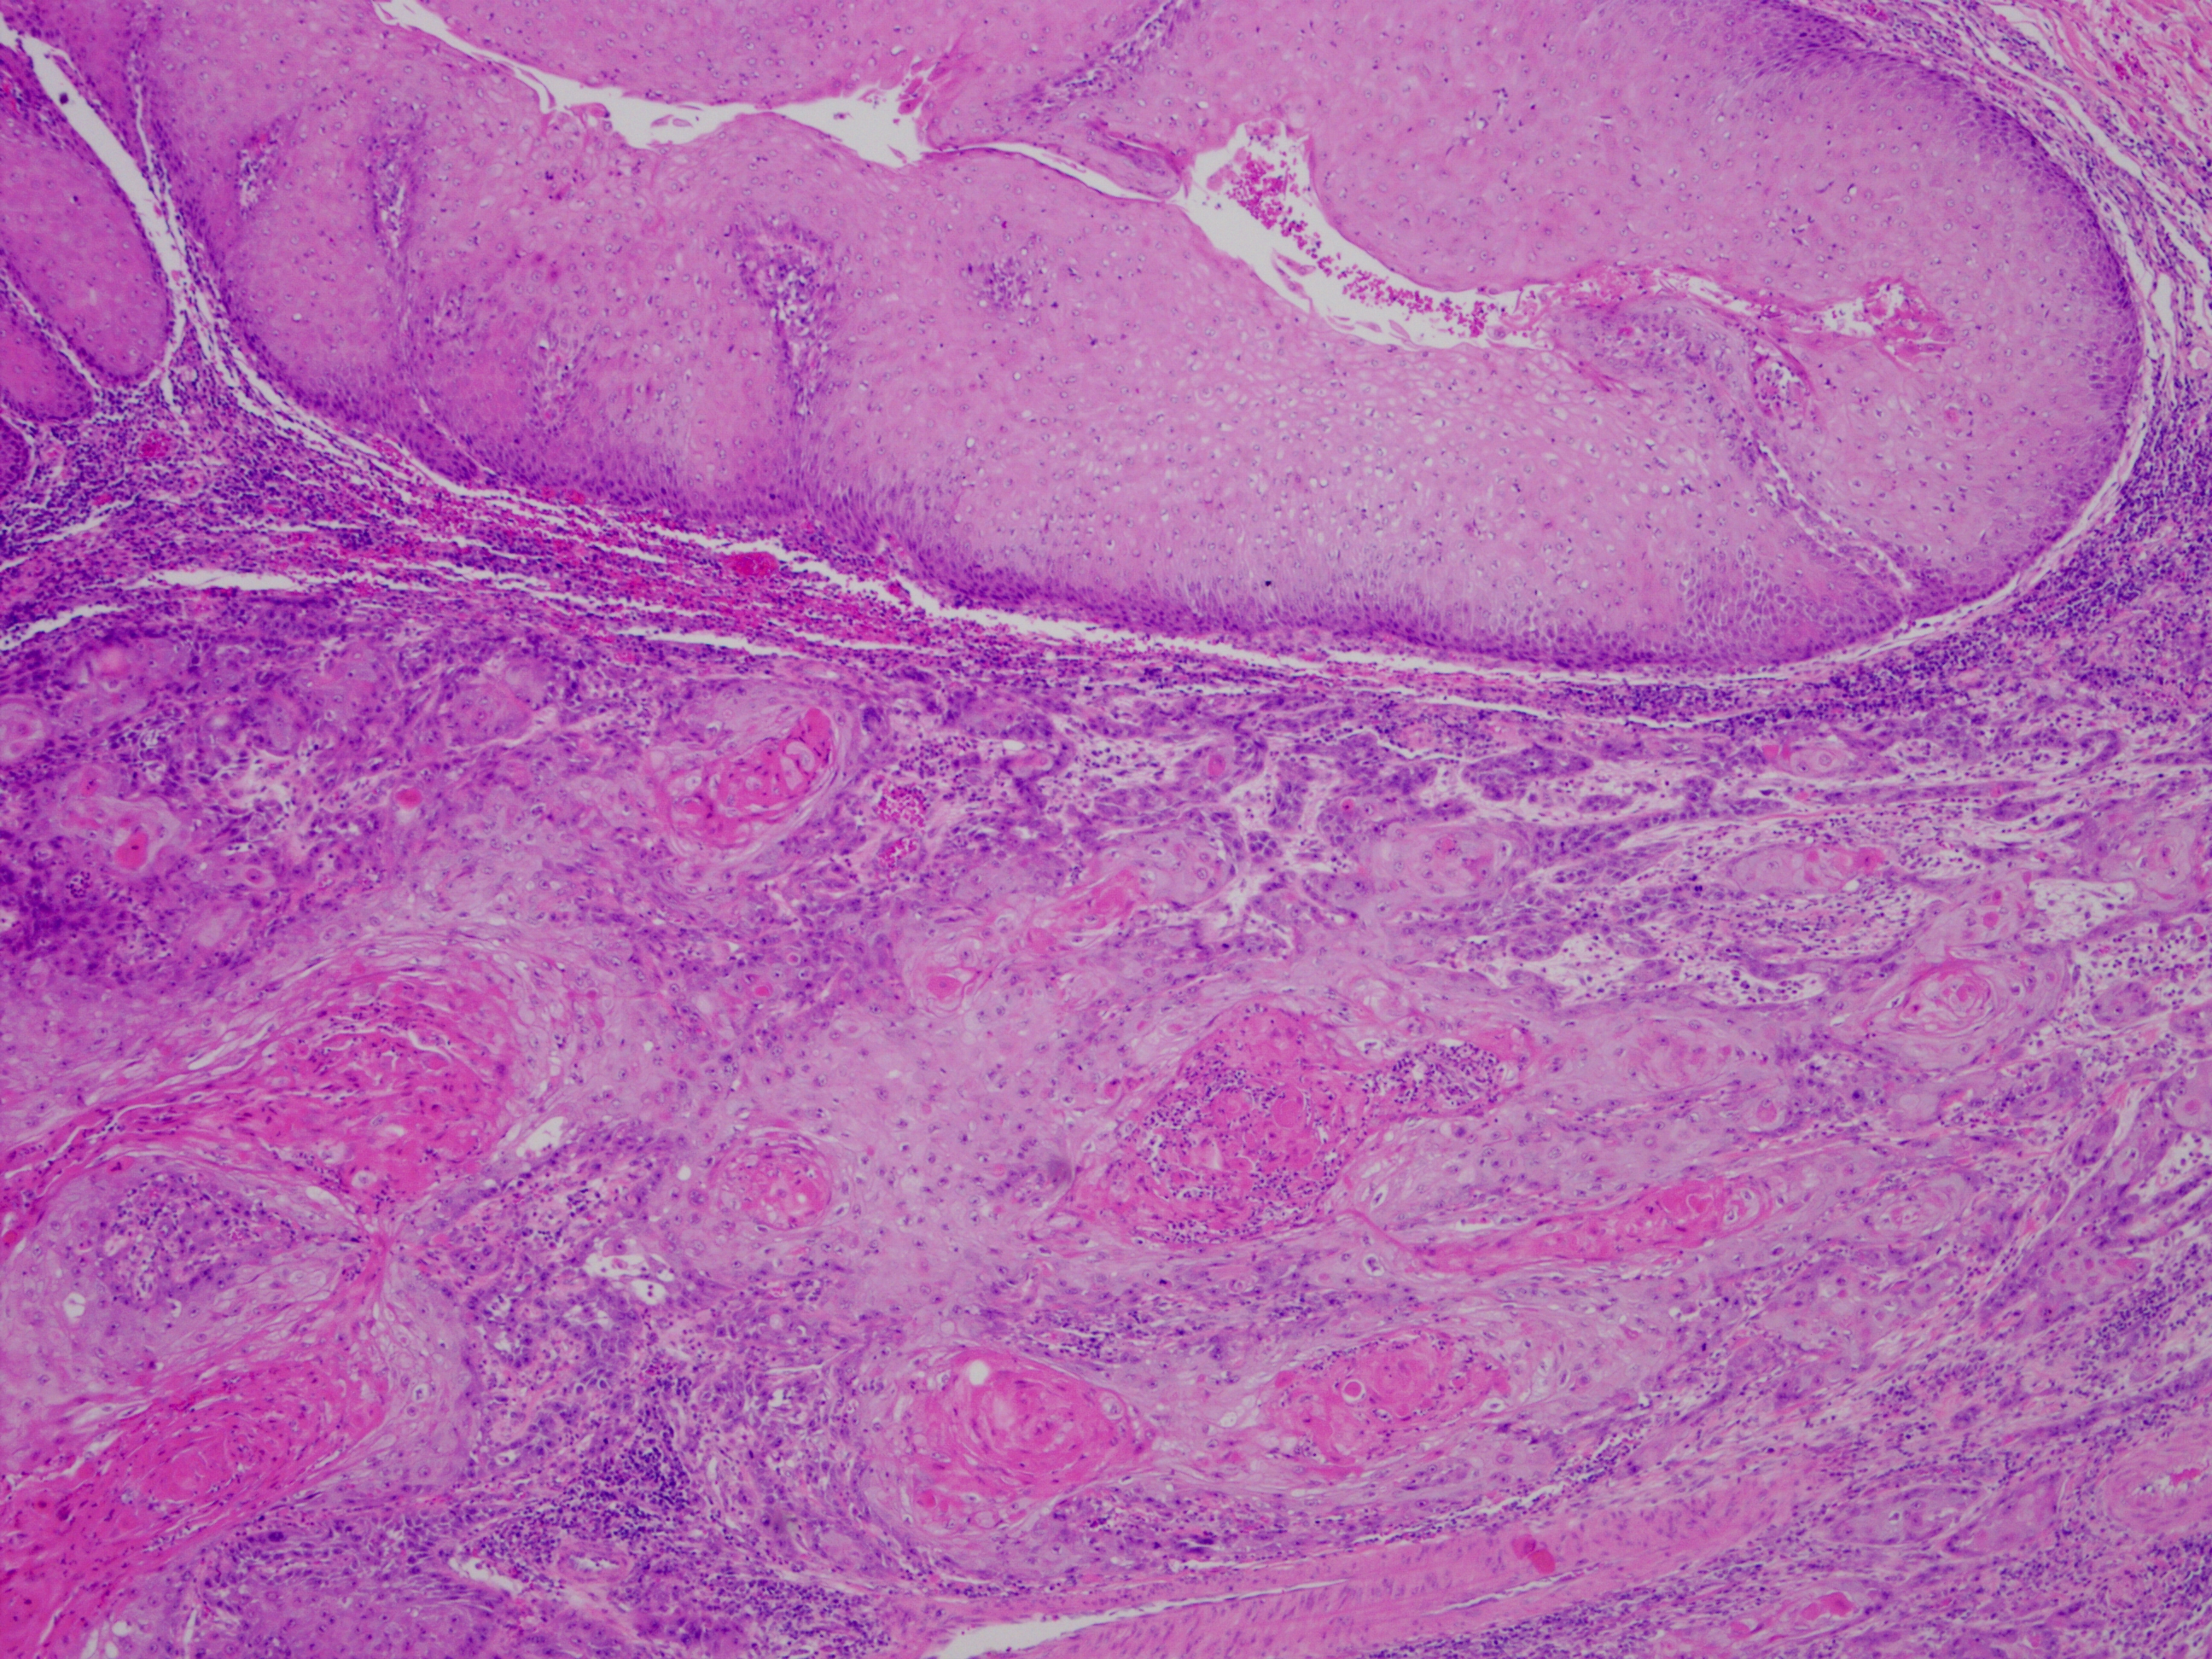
Above: original magnification ×40.
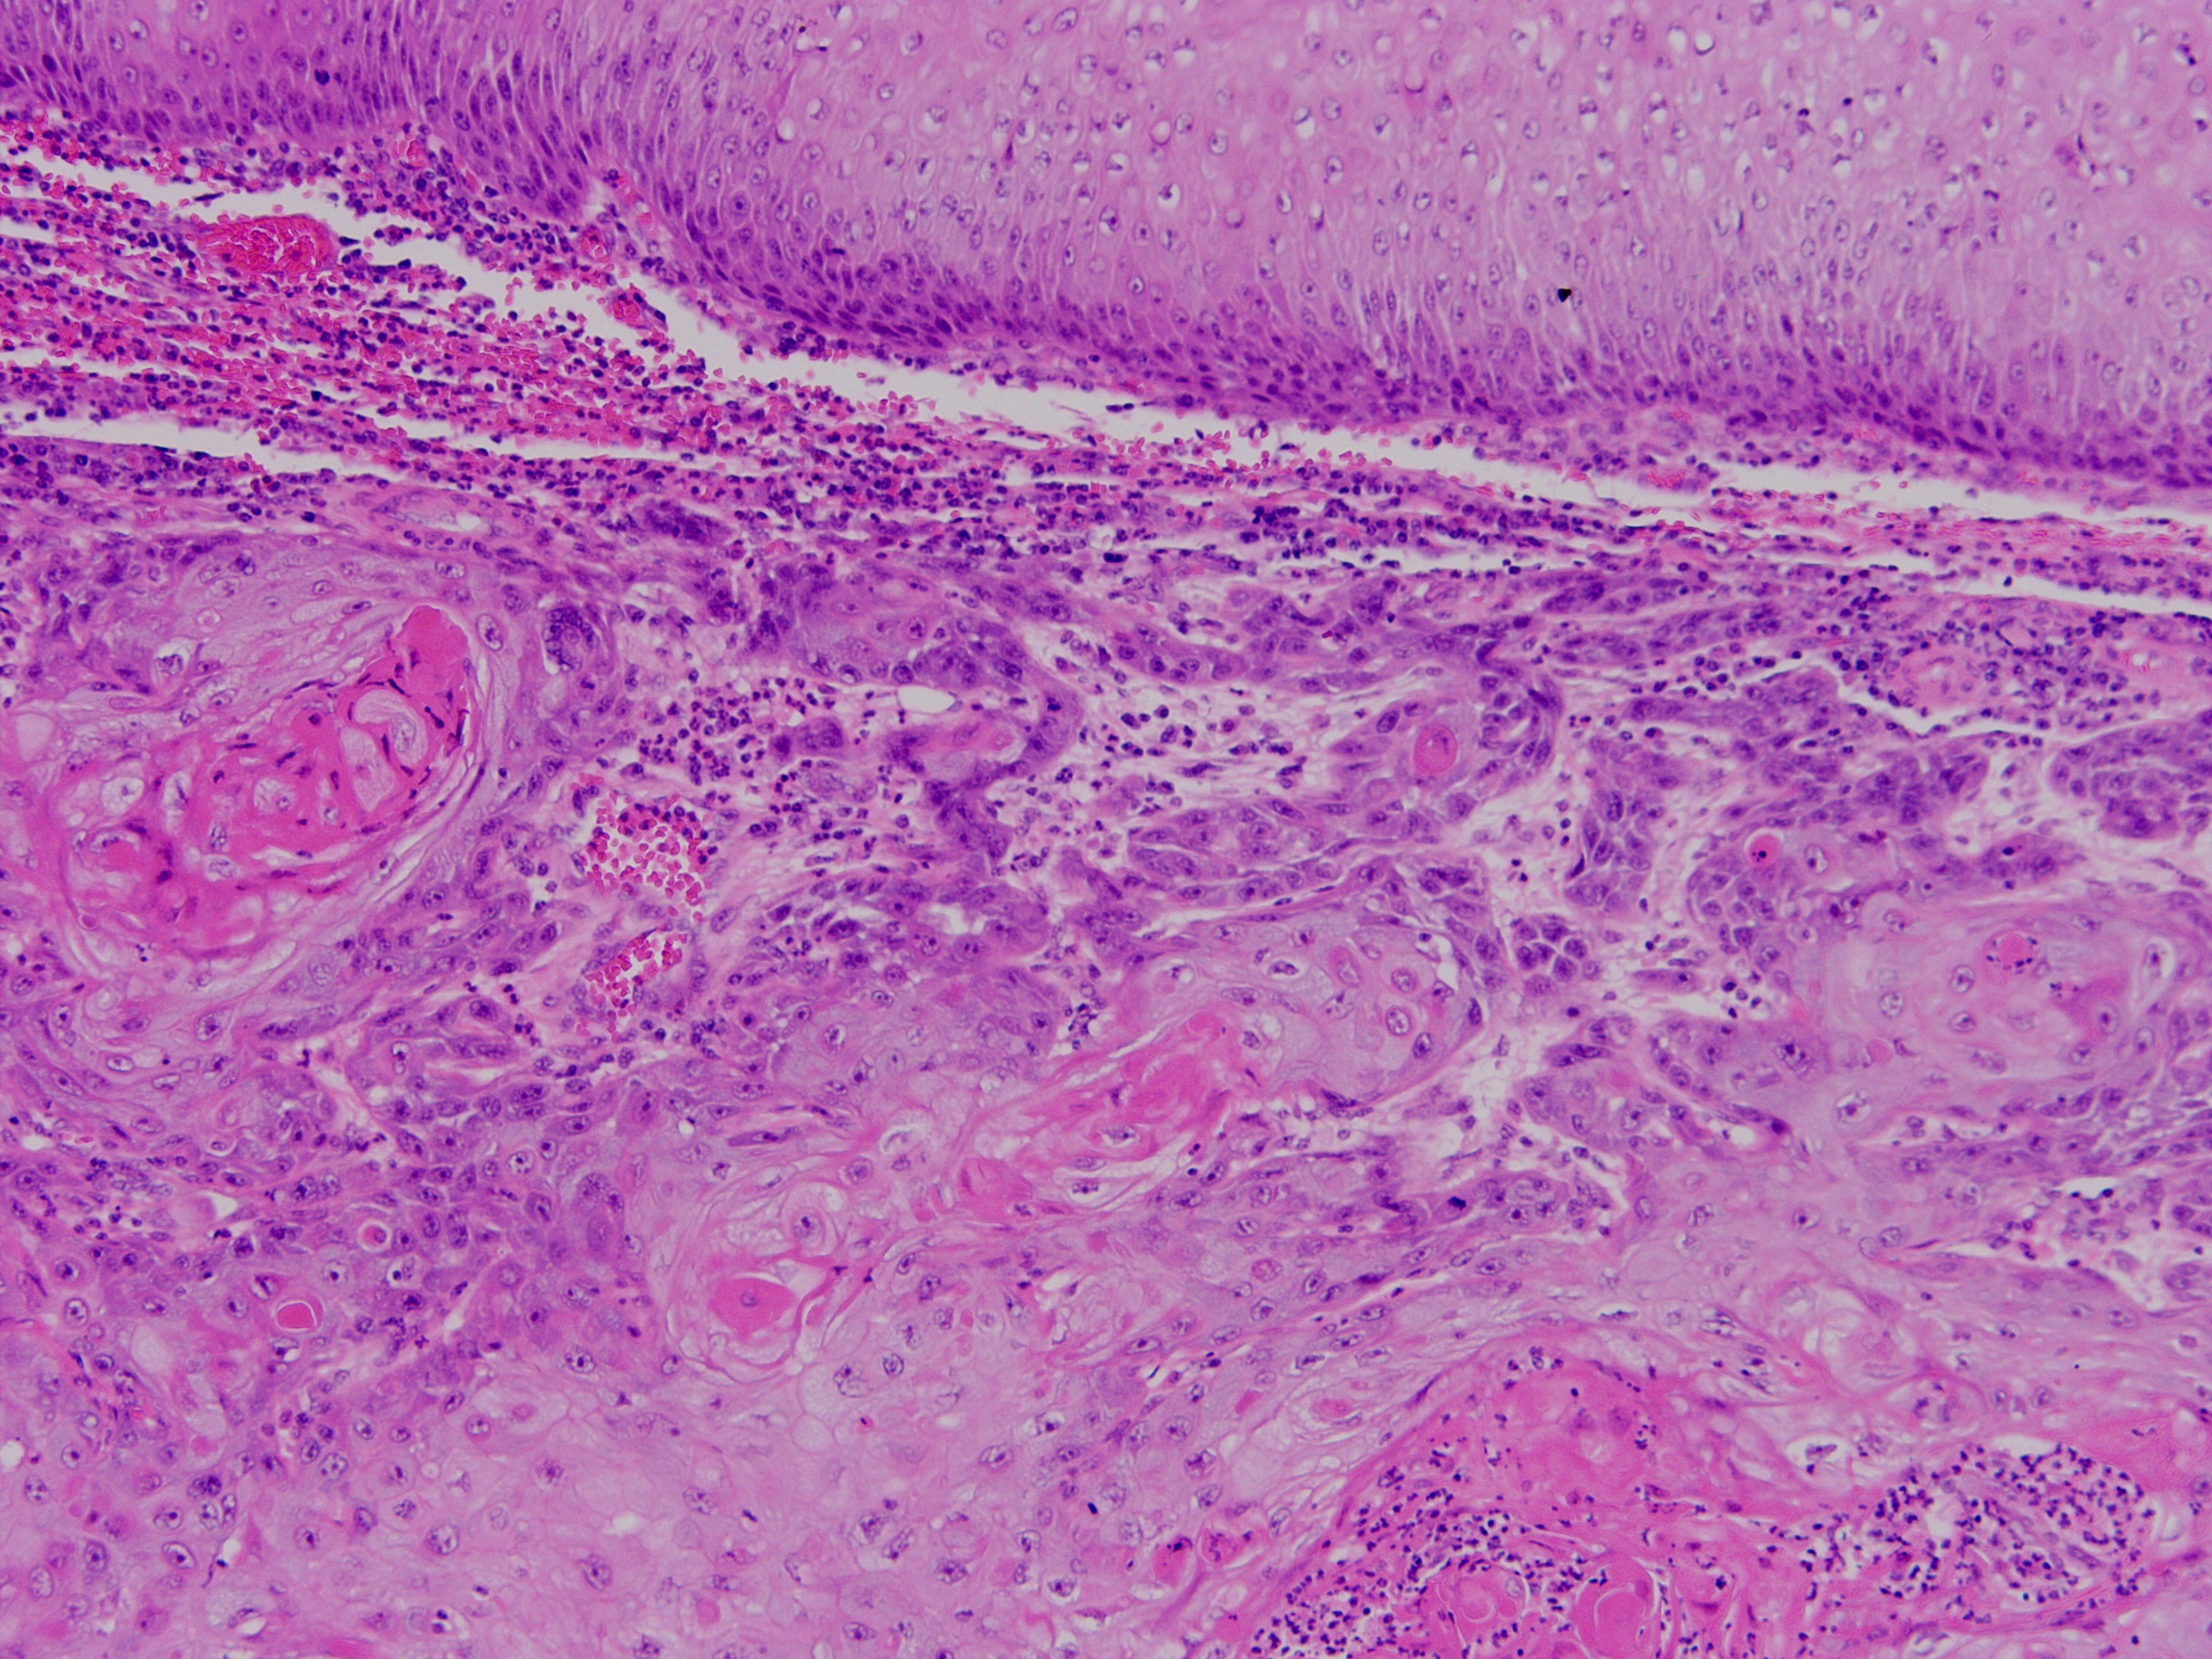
Above: original magnification ×100.
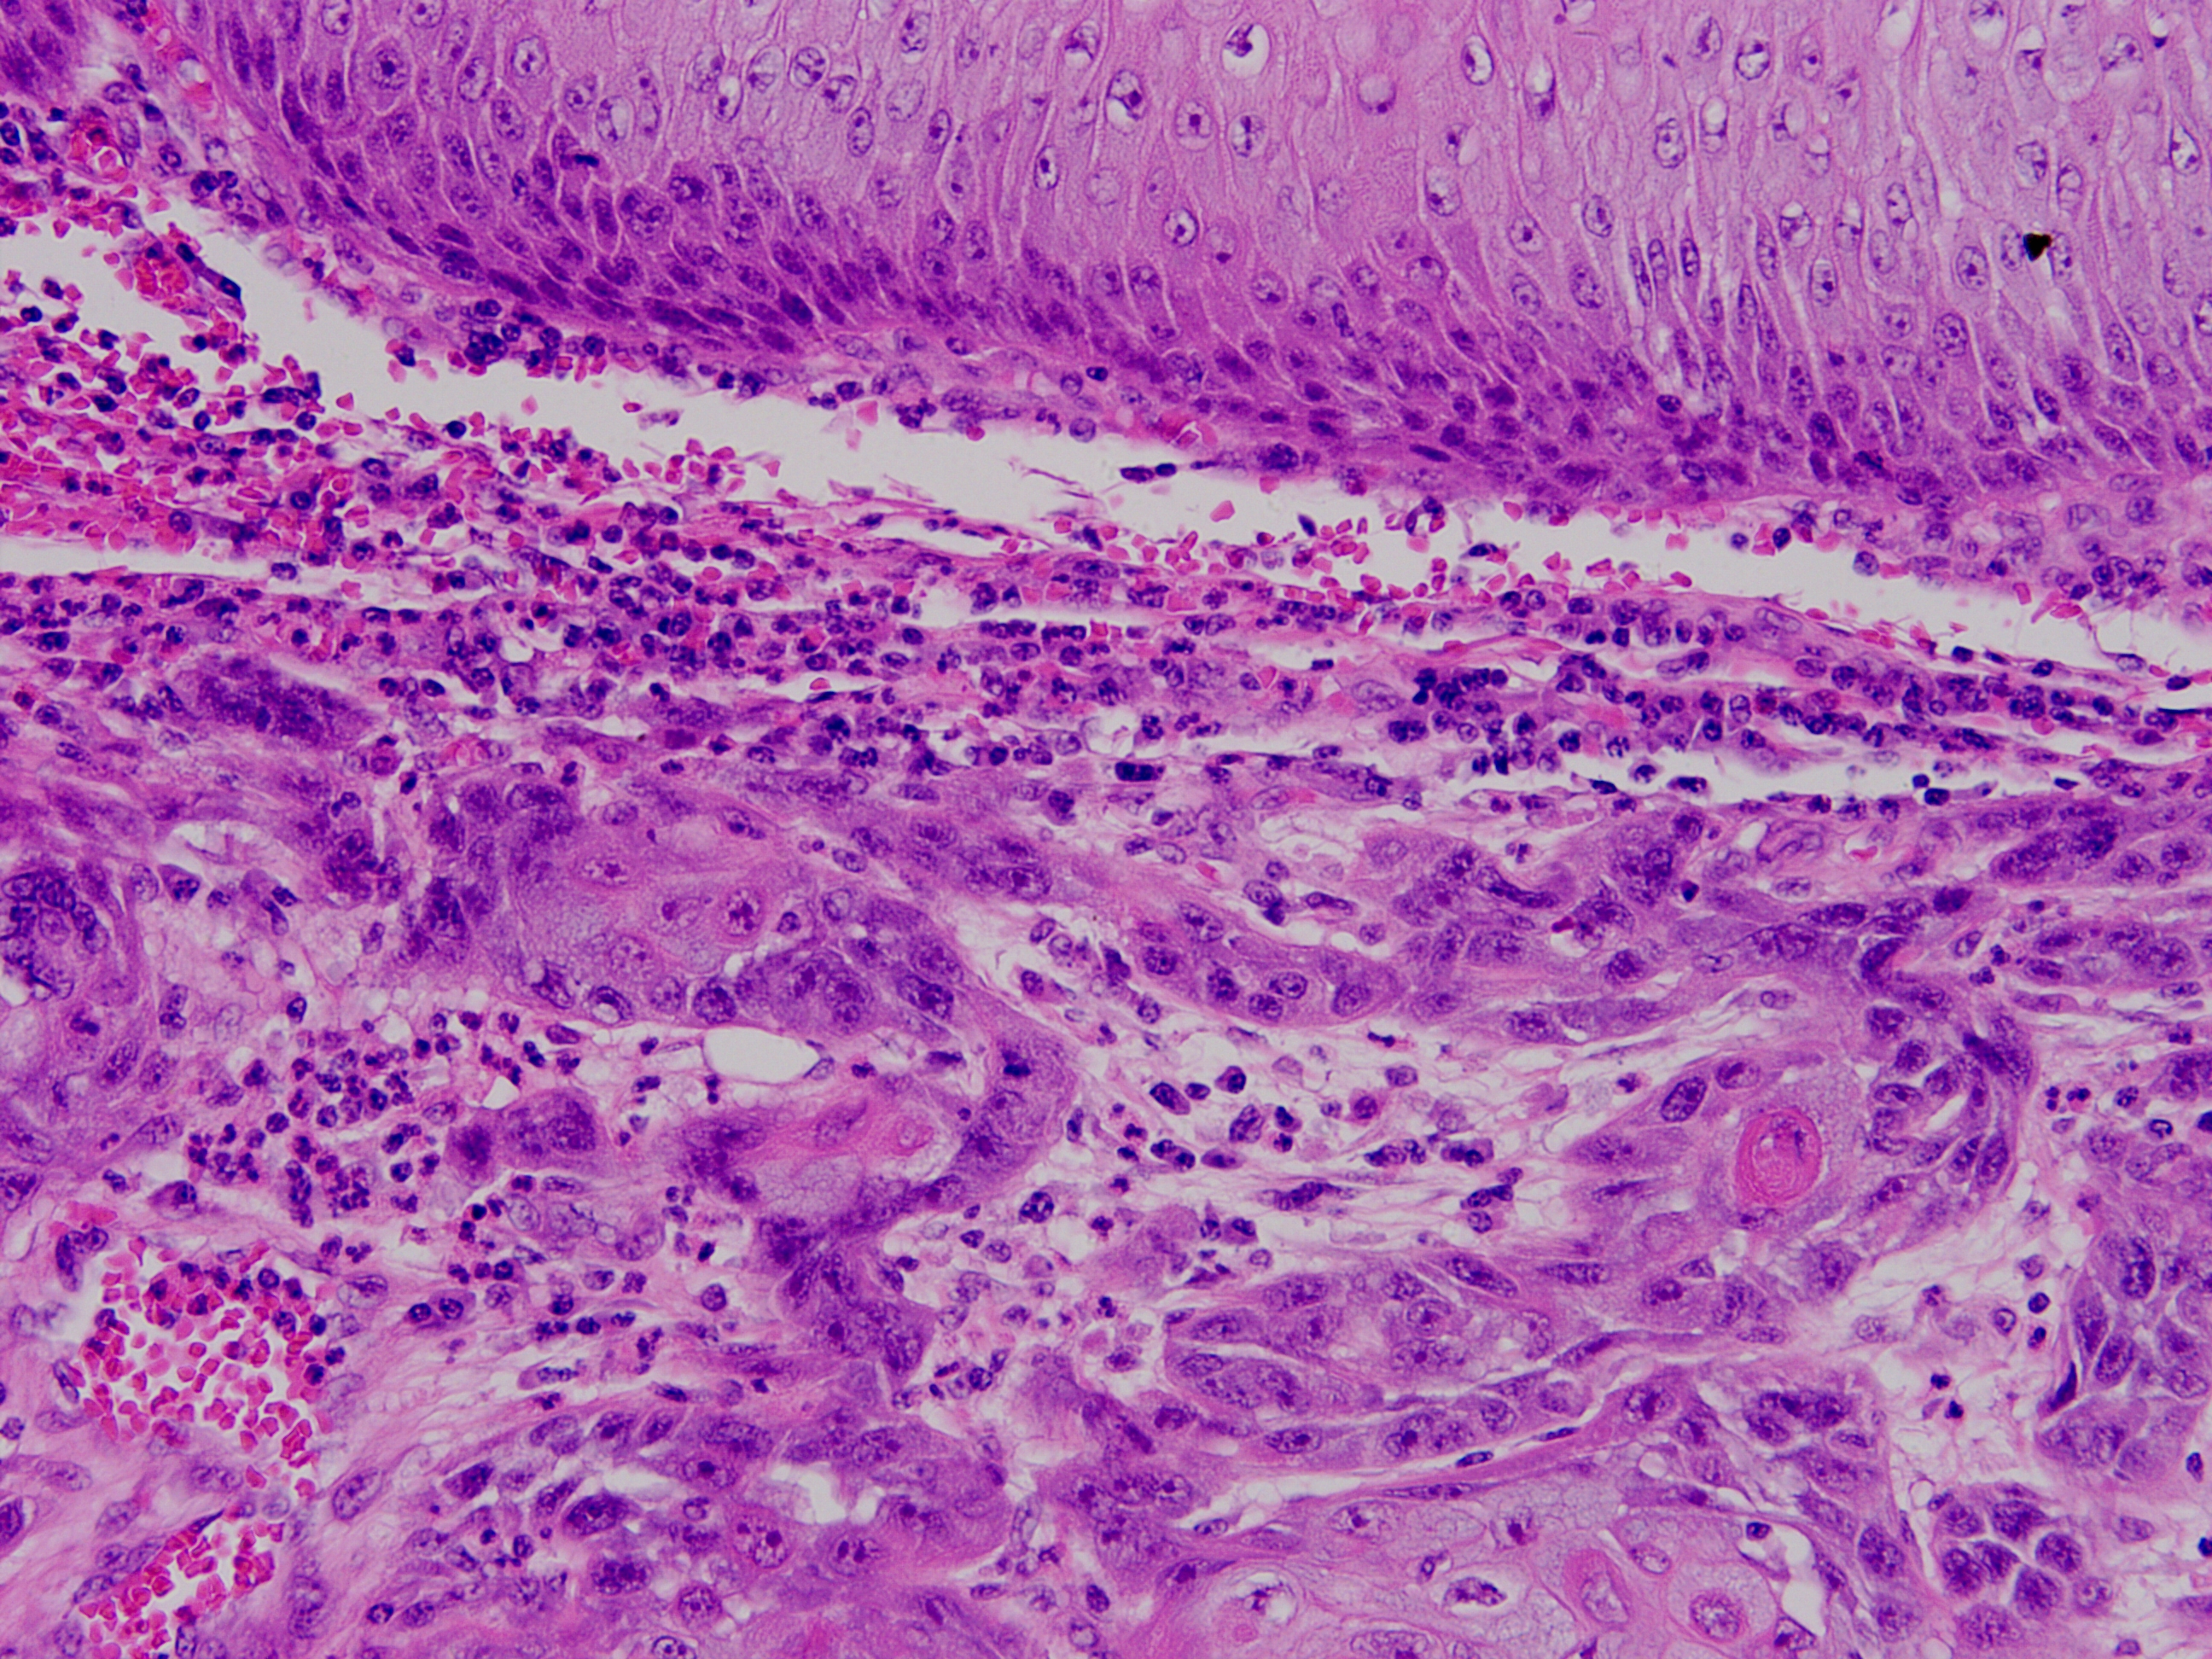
Above: original magnification ×200.
Paraffin section from the gingiva or jaw, H&E: three microscope photos from the lesion.
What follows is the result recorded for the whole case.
Diagnosis: oral squamous cell carcinoma
Tumor differentiation: well differentiated